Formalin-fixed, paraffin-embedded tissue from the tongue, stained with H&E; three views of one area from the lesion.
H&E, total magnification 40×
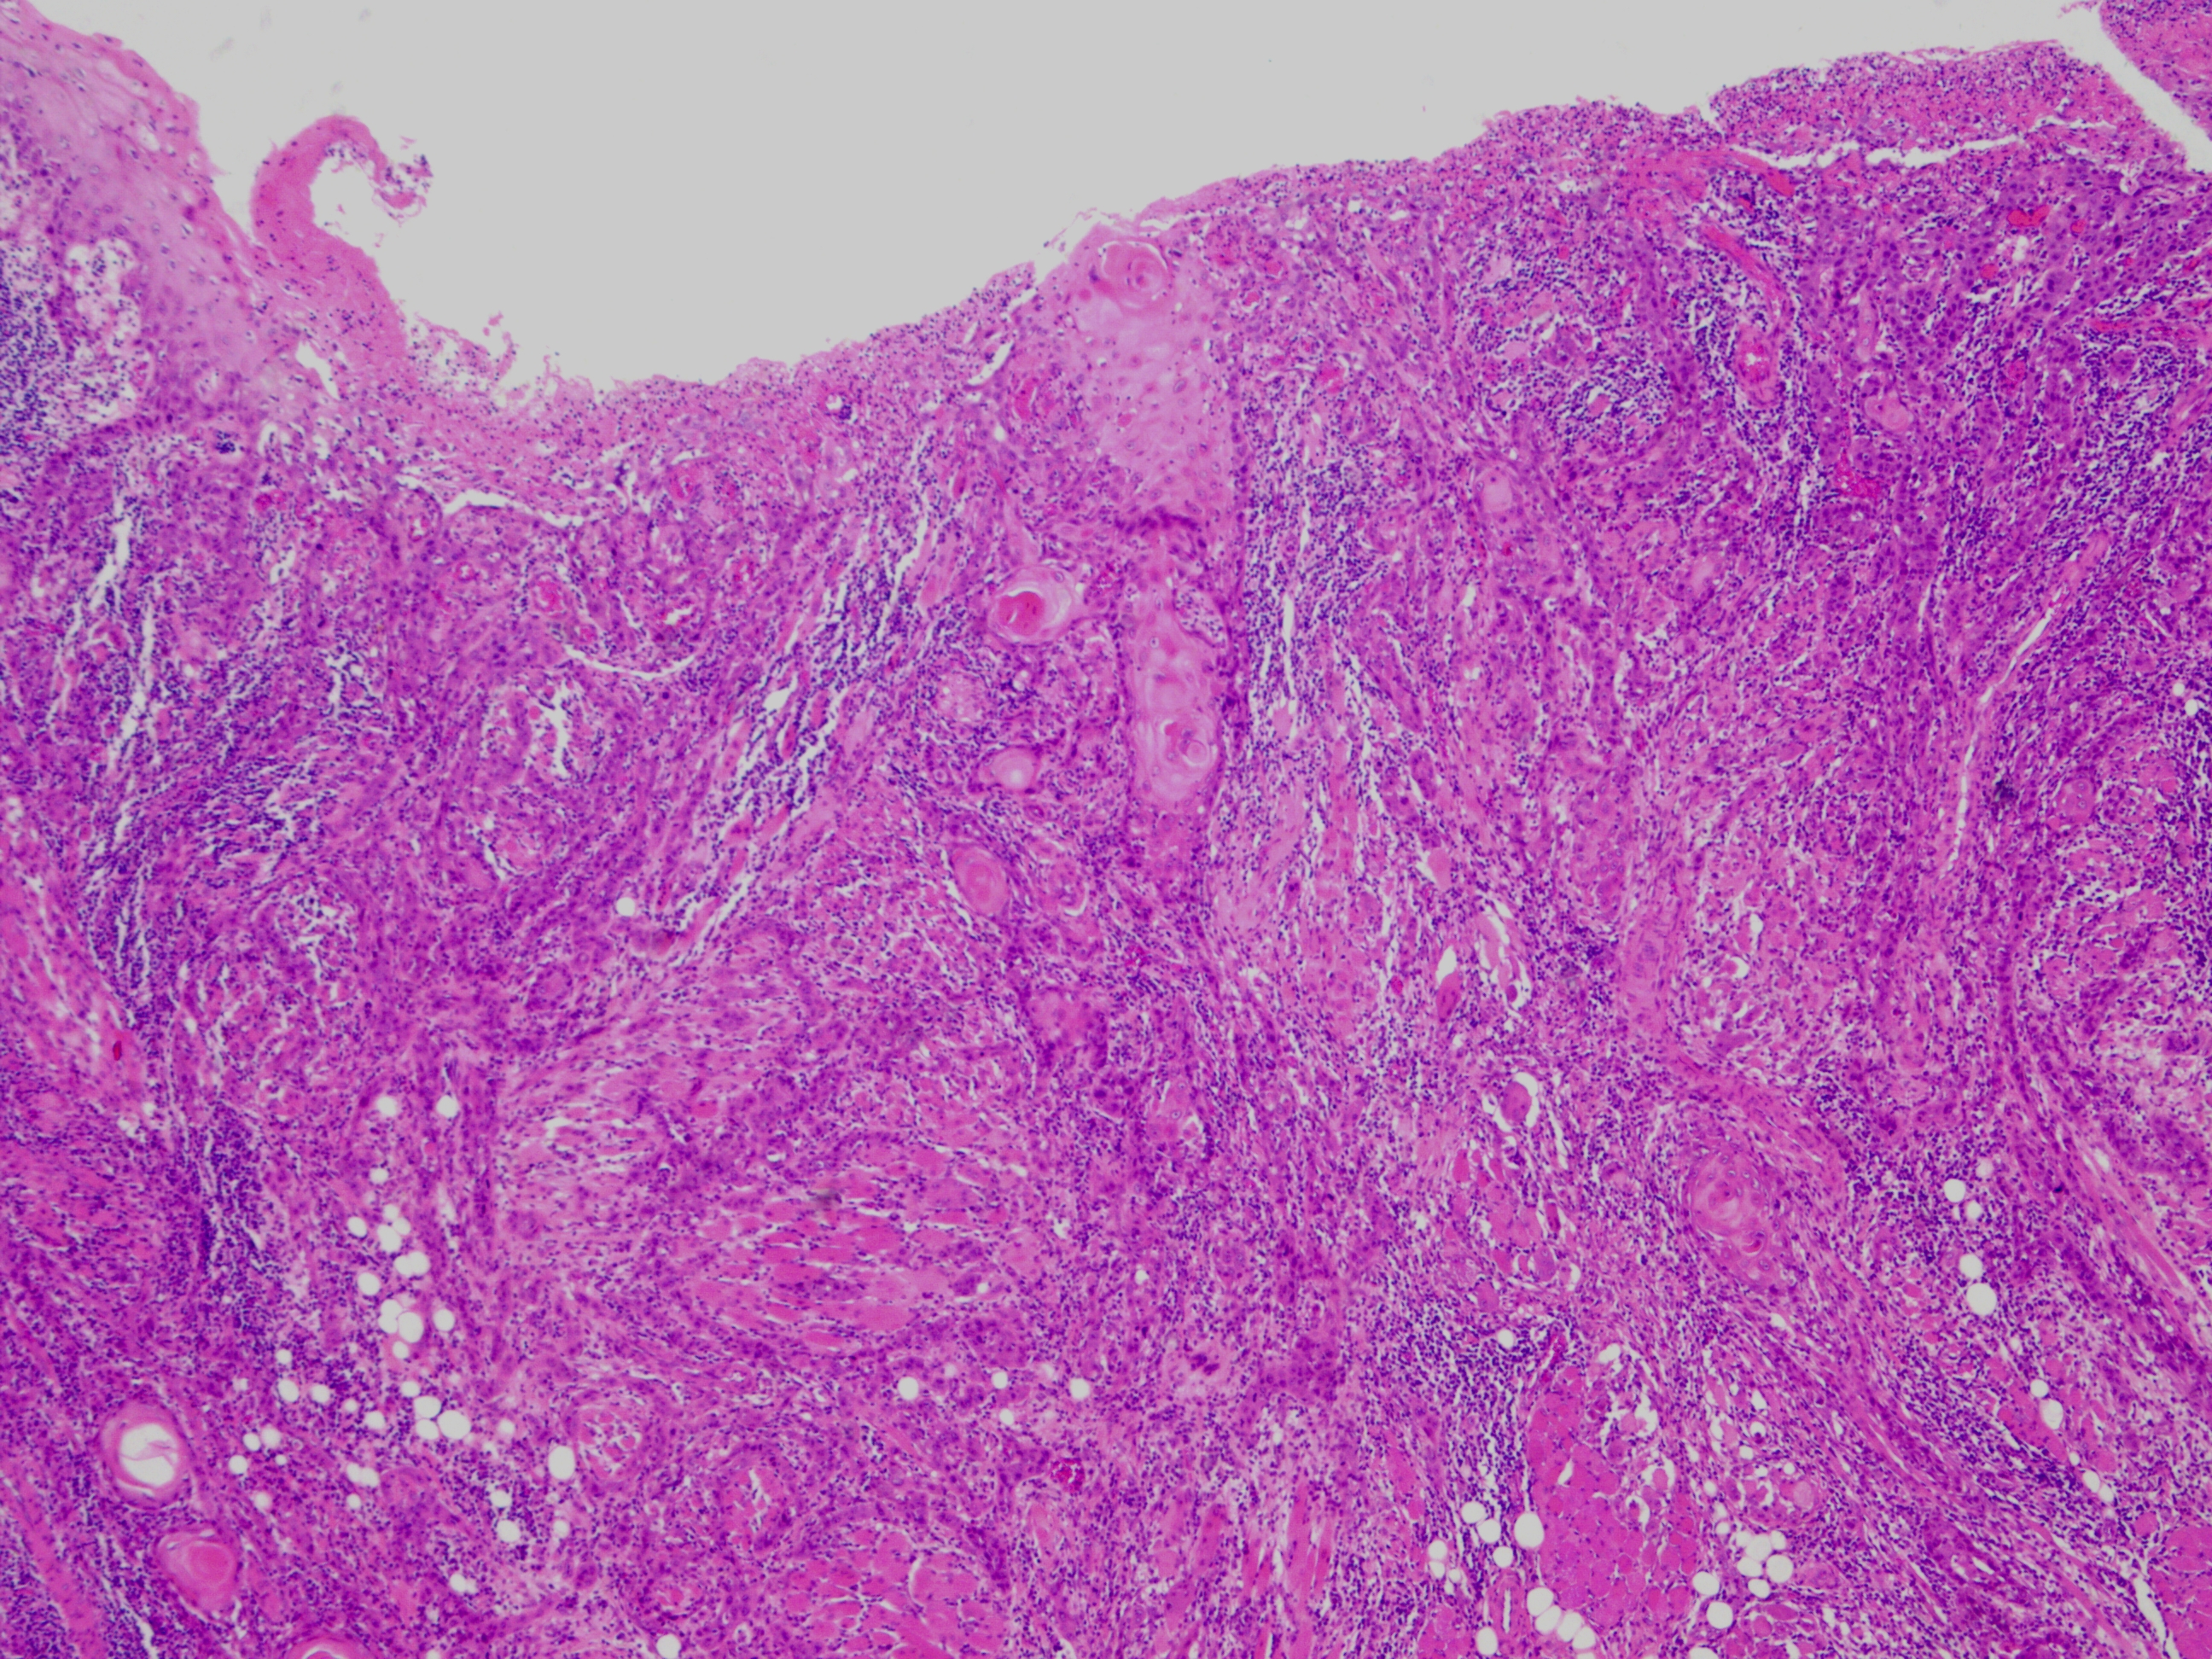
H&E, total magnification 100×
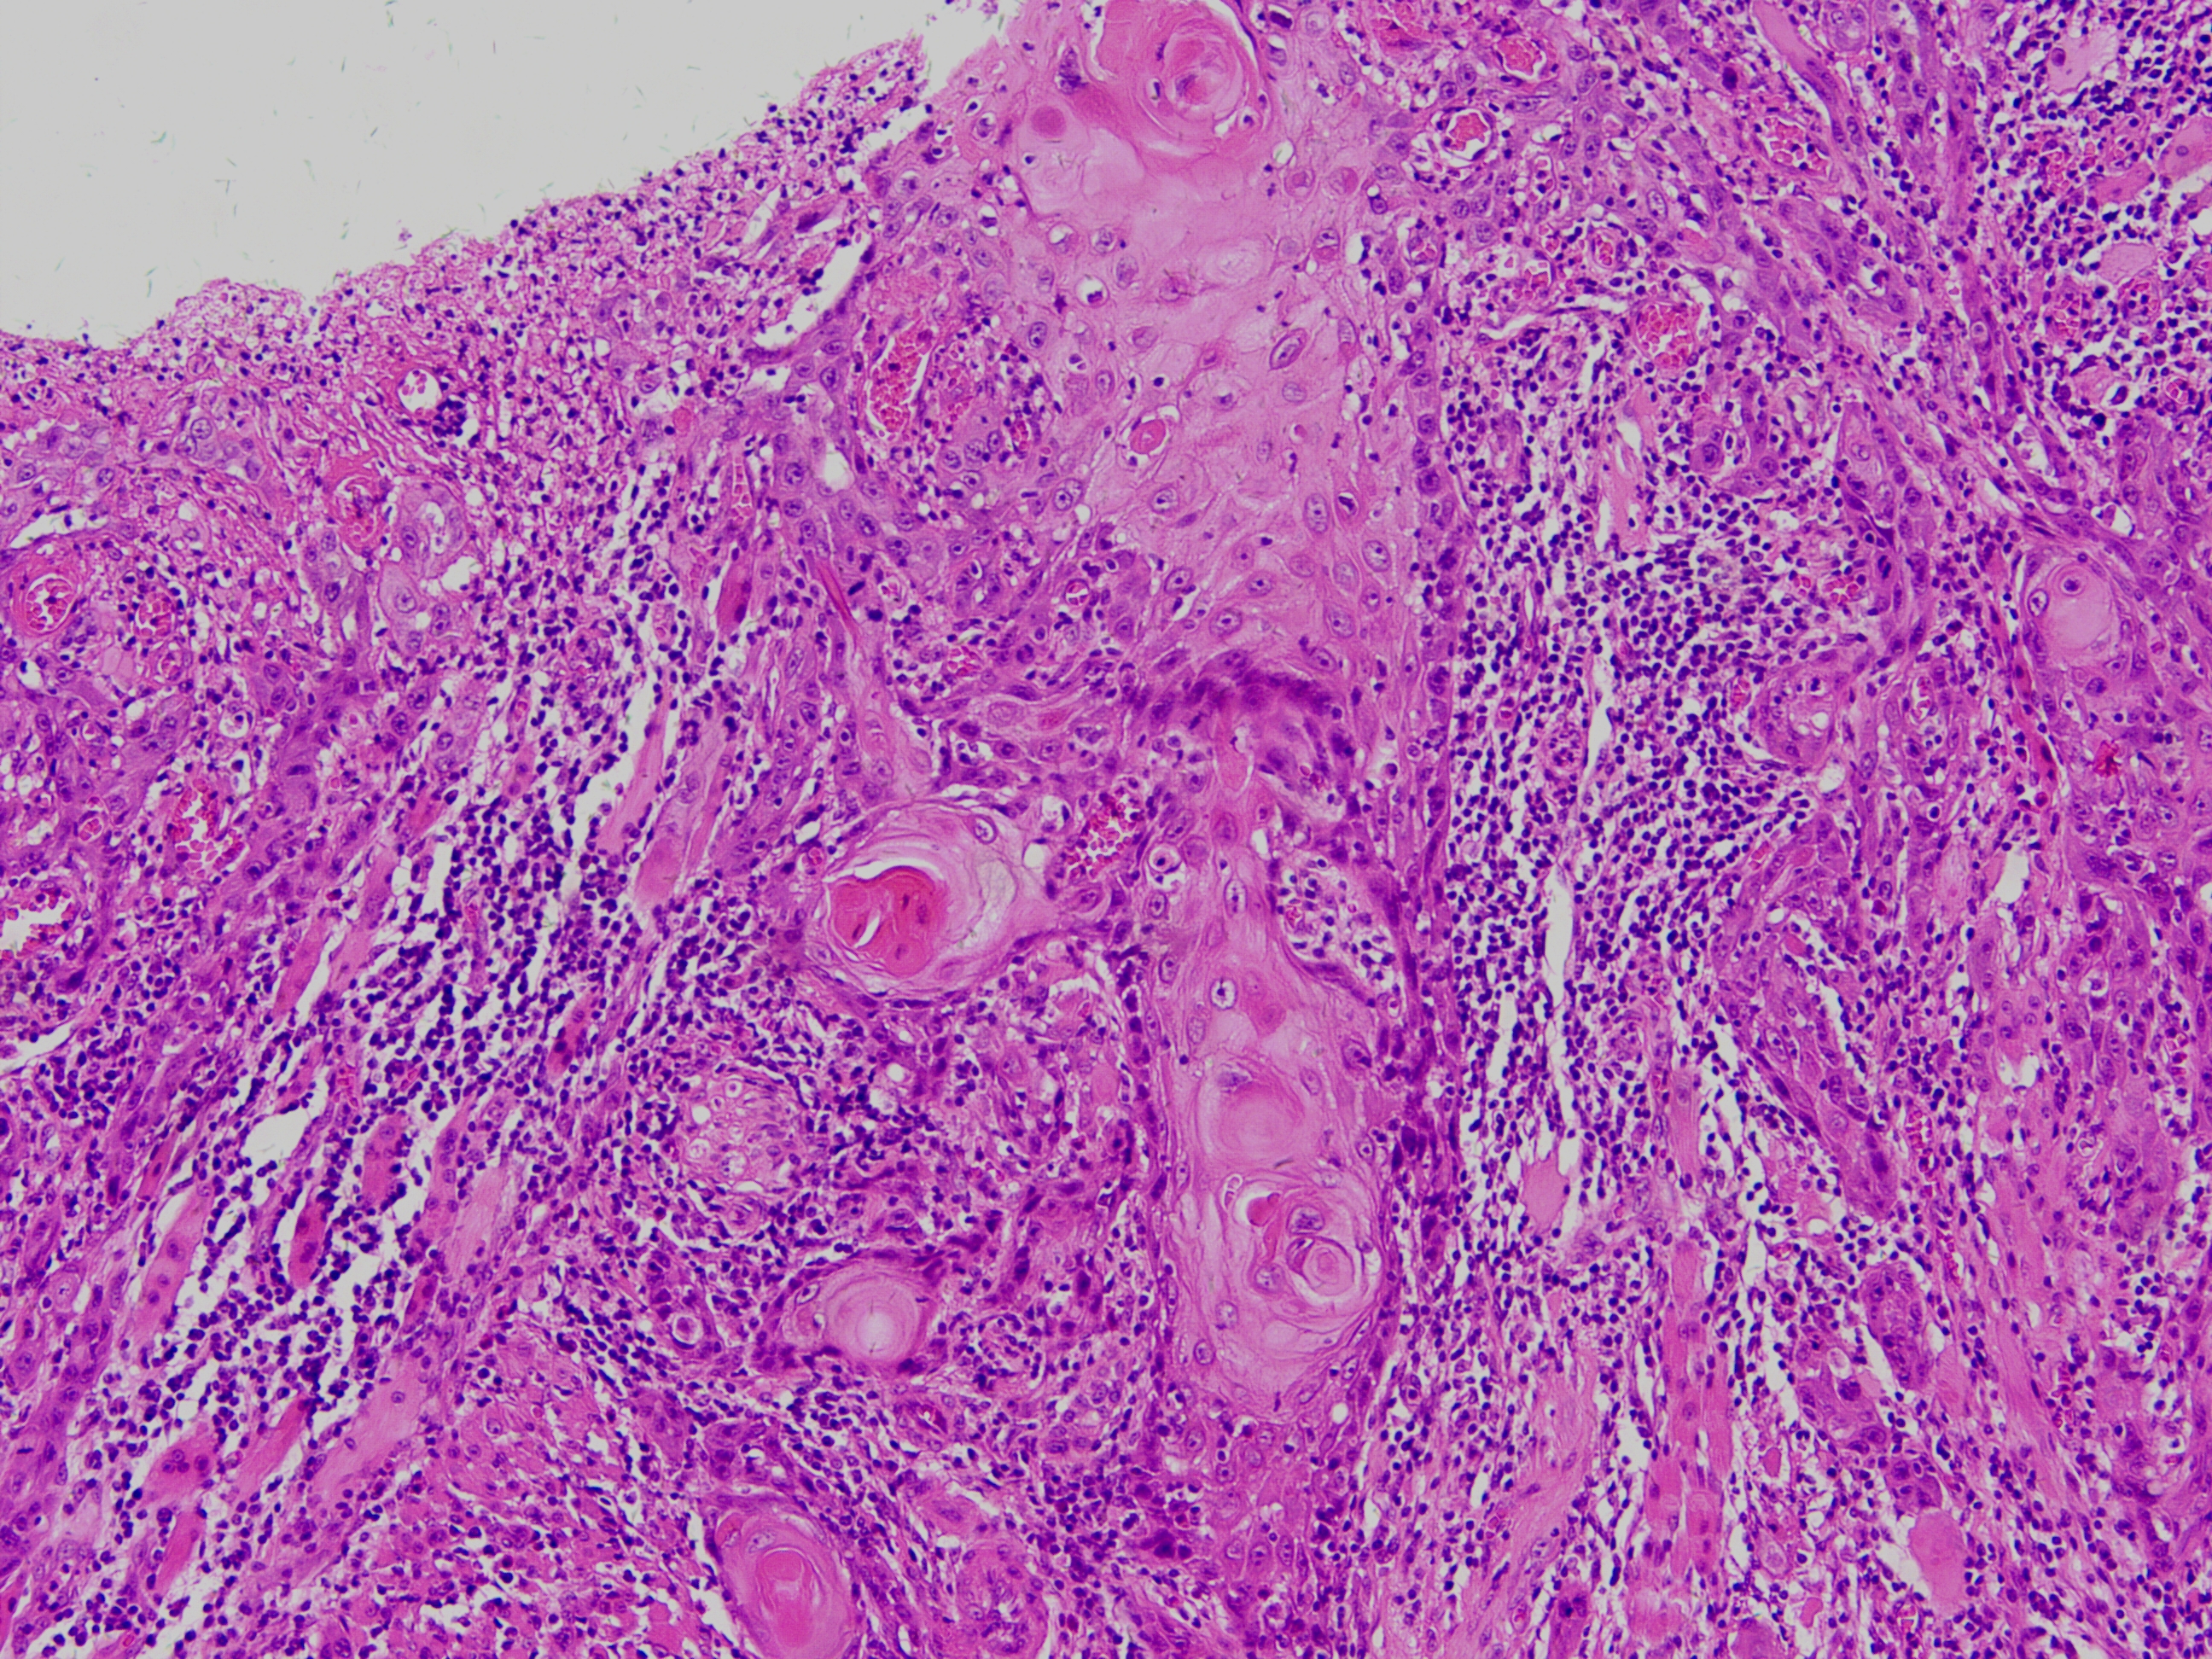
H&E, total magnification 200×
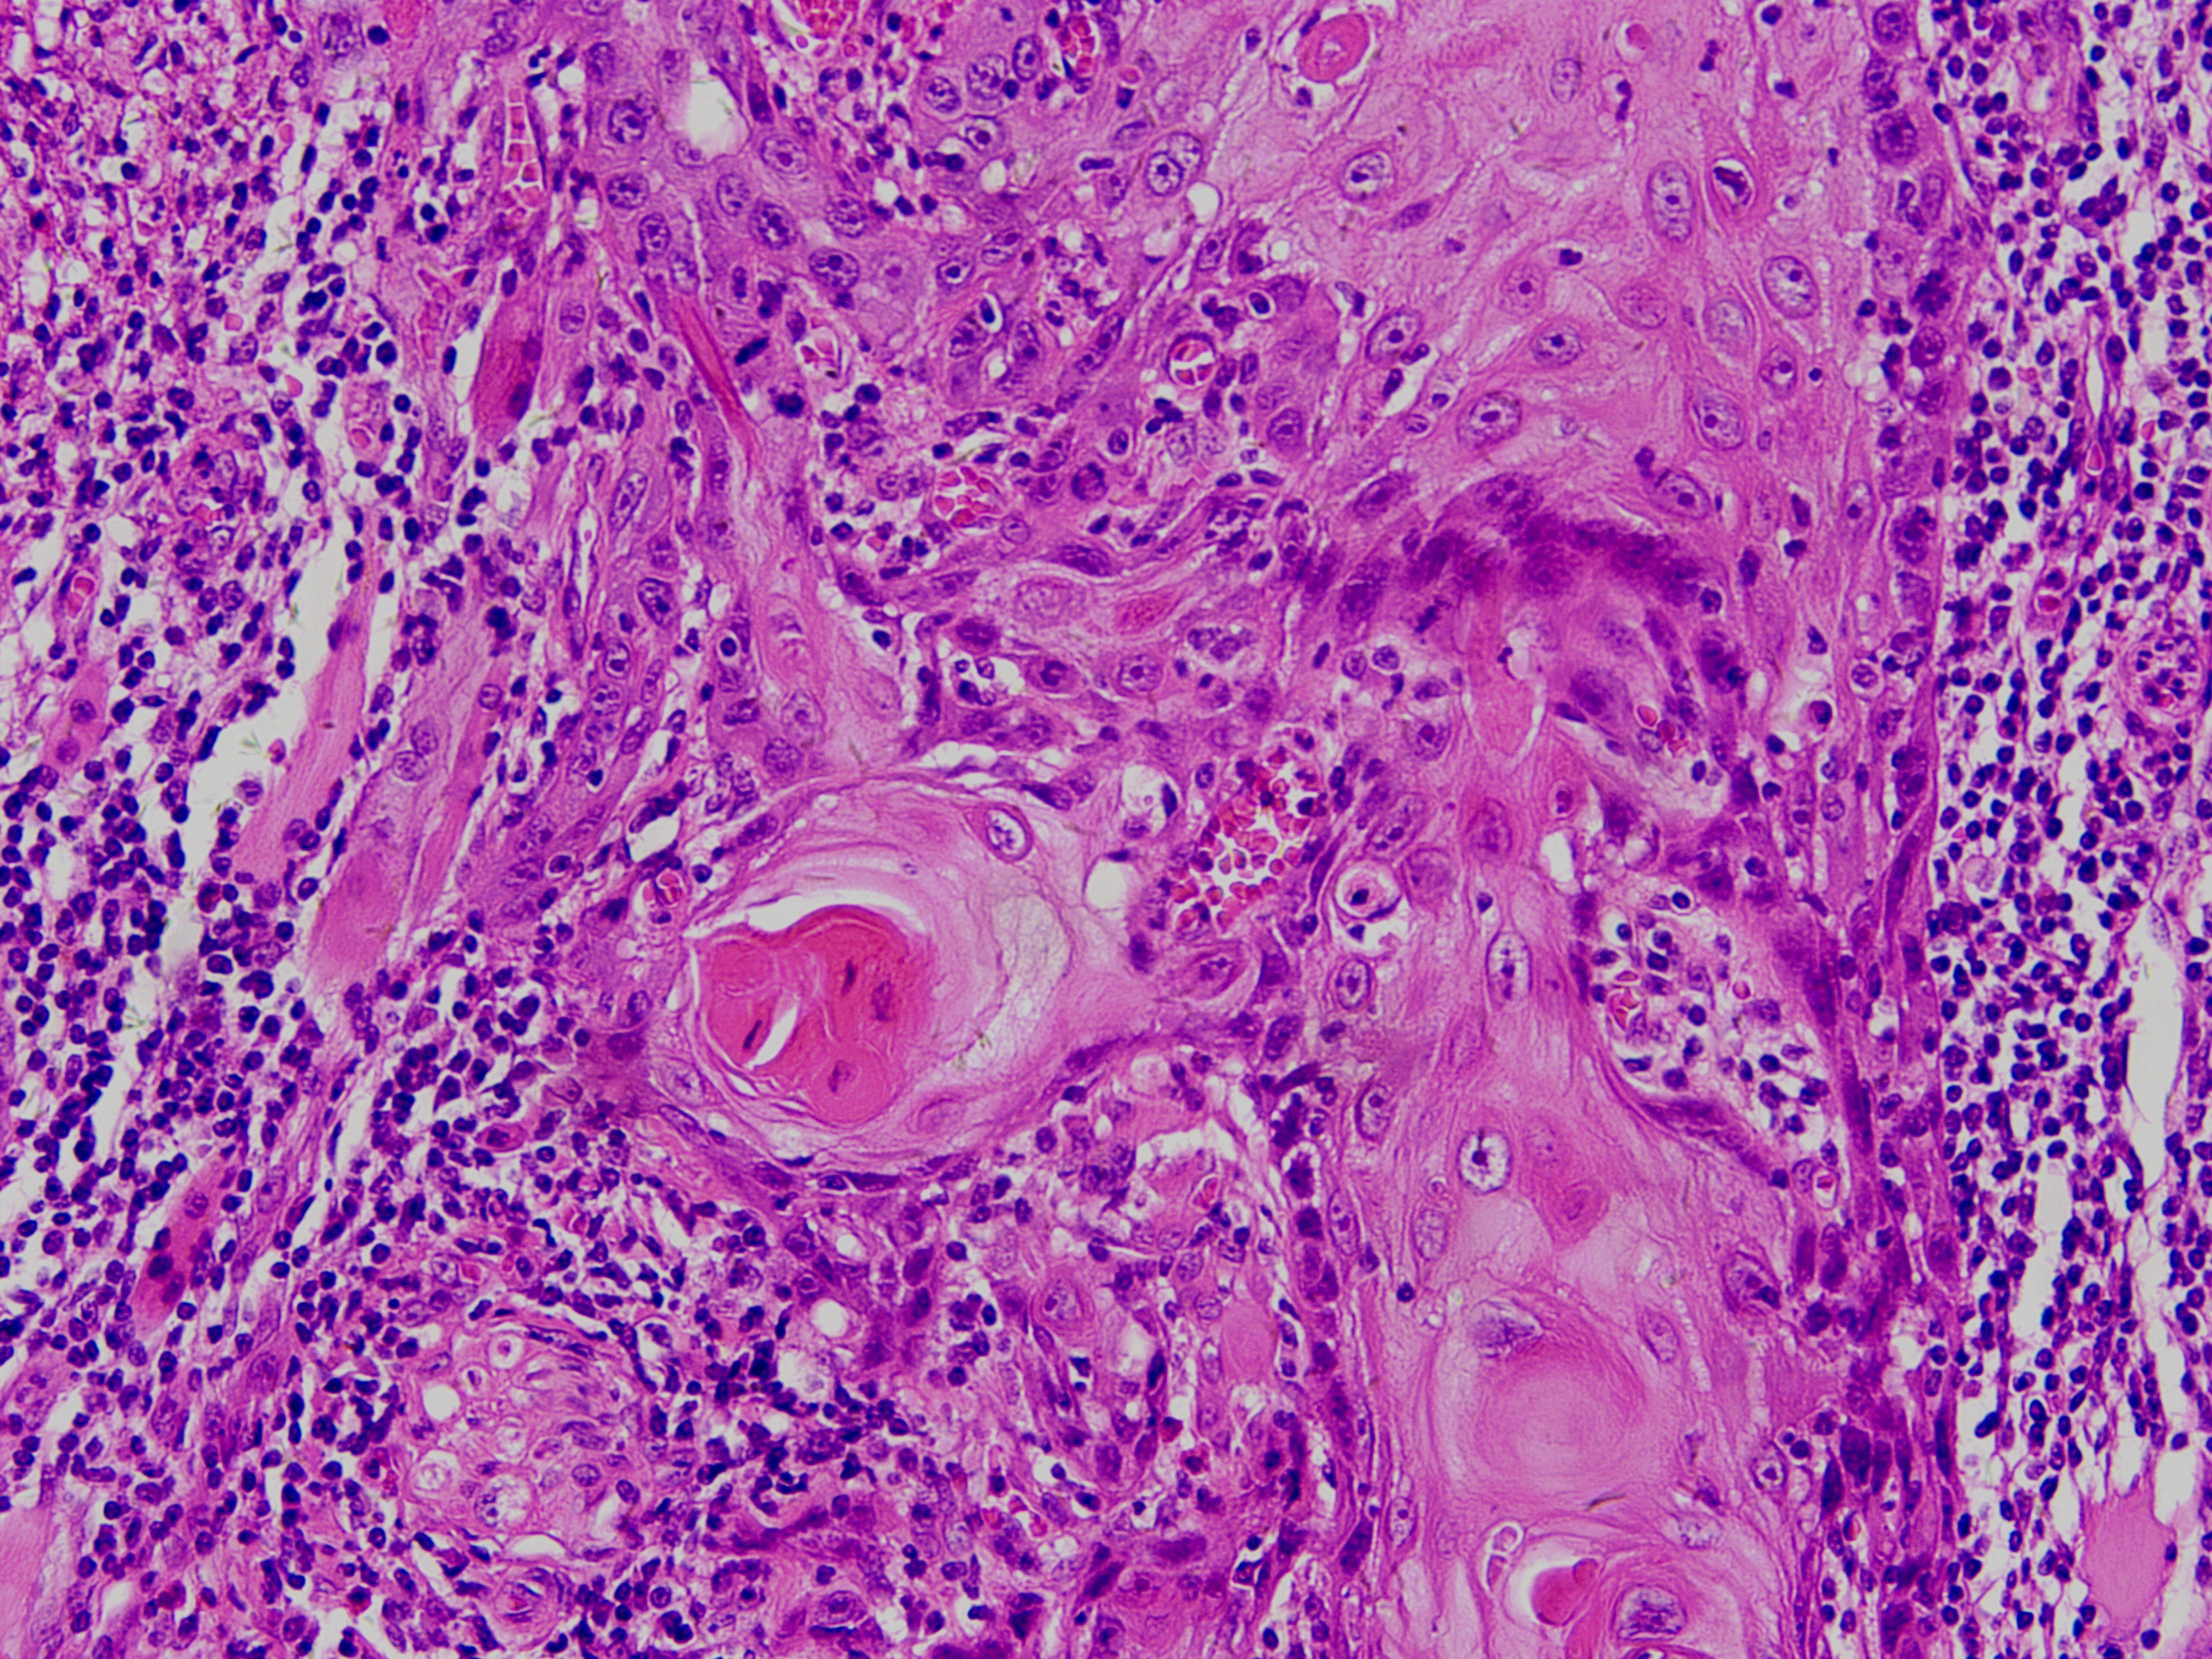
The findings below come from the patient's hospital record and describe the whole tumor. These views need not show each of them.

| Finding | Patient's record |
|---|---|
| Diagnosis | squamous cell carcinoma |
| Tumor differentiation | moderately differentiated |
| Intravascular tumor emboli | not noted |
| Perineural invasion (PNI) | not noted |
| Regional lymph node metastasis | noted |
| Resection margin | negative |